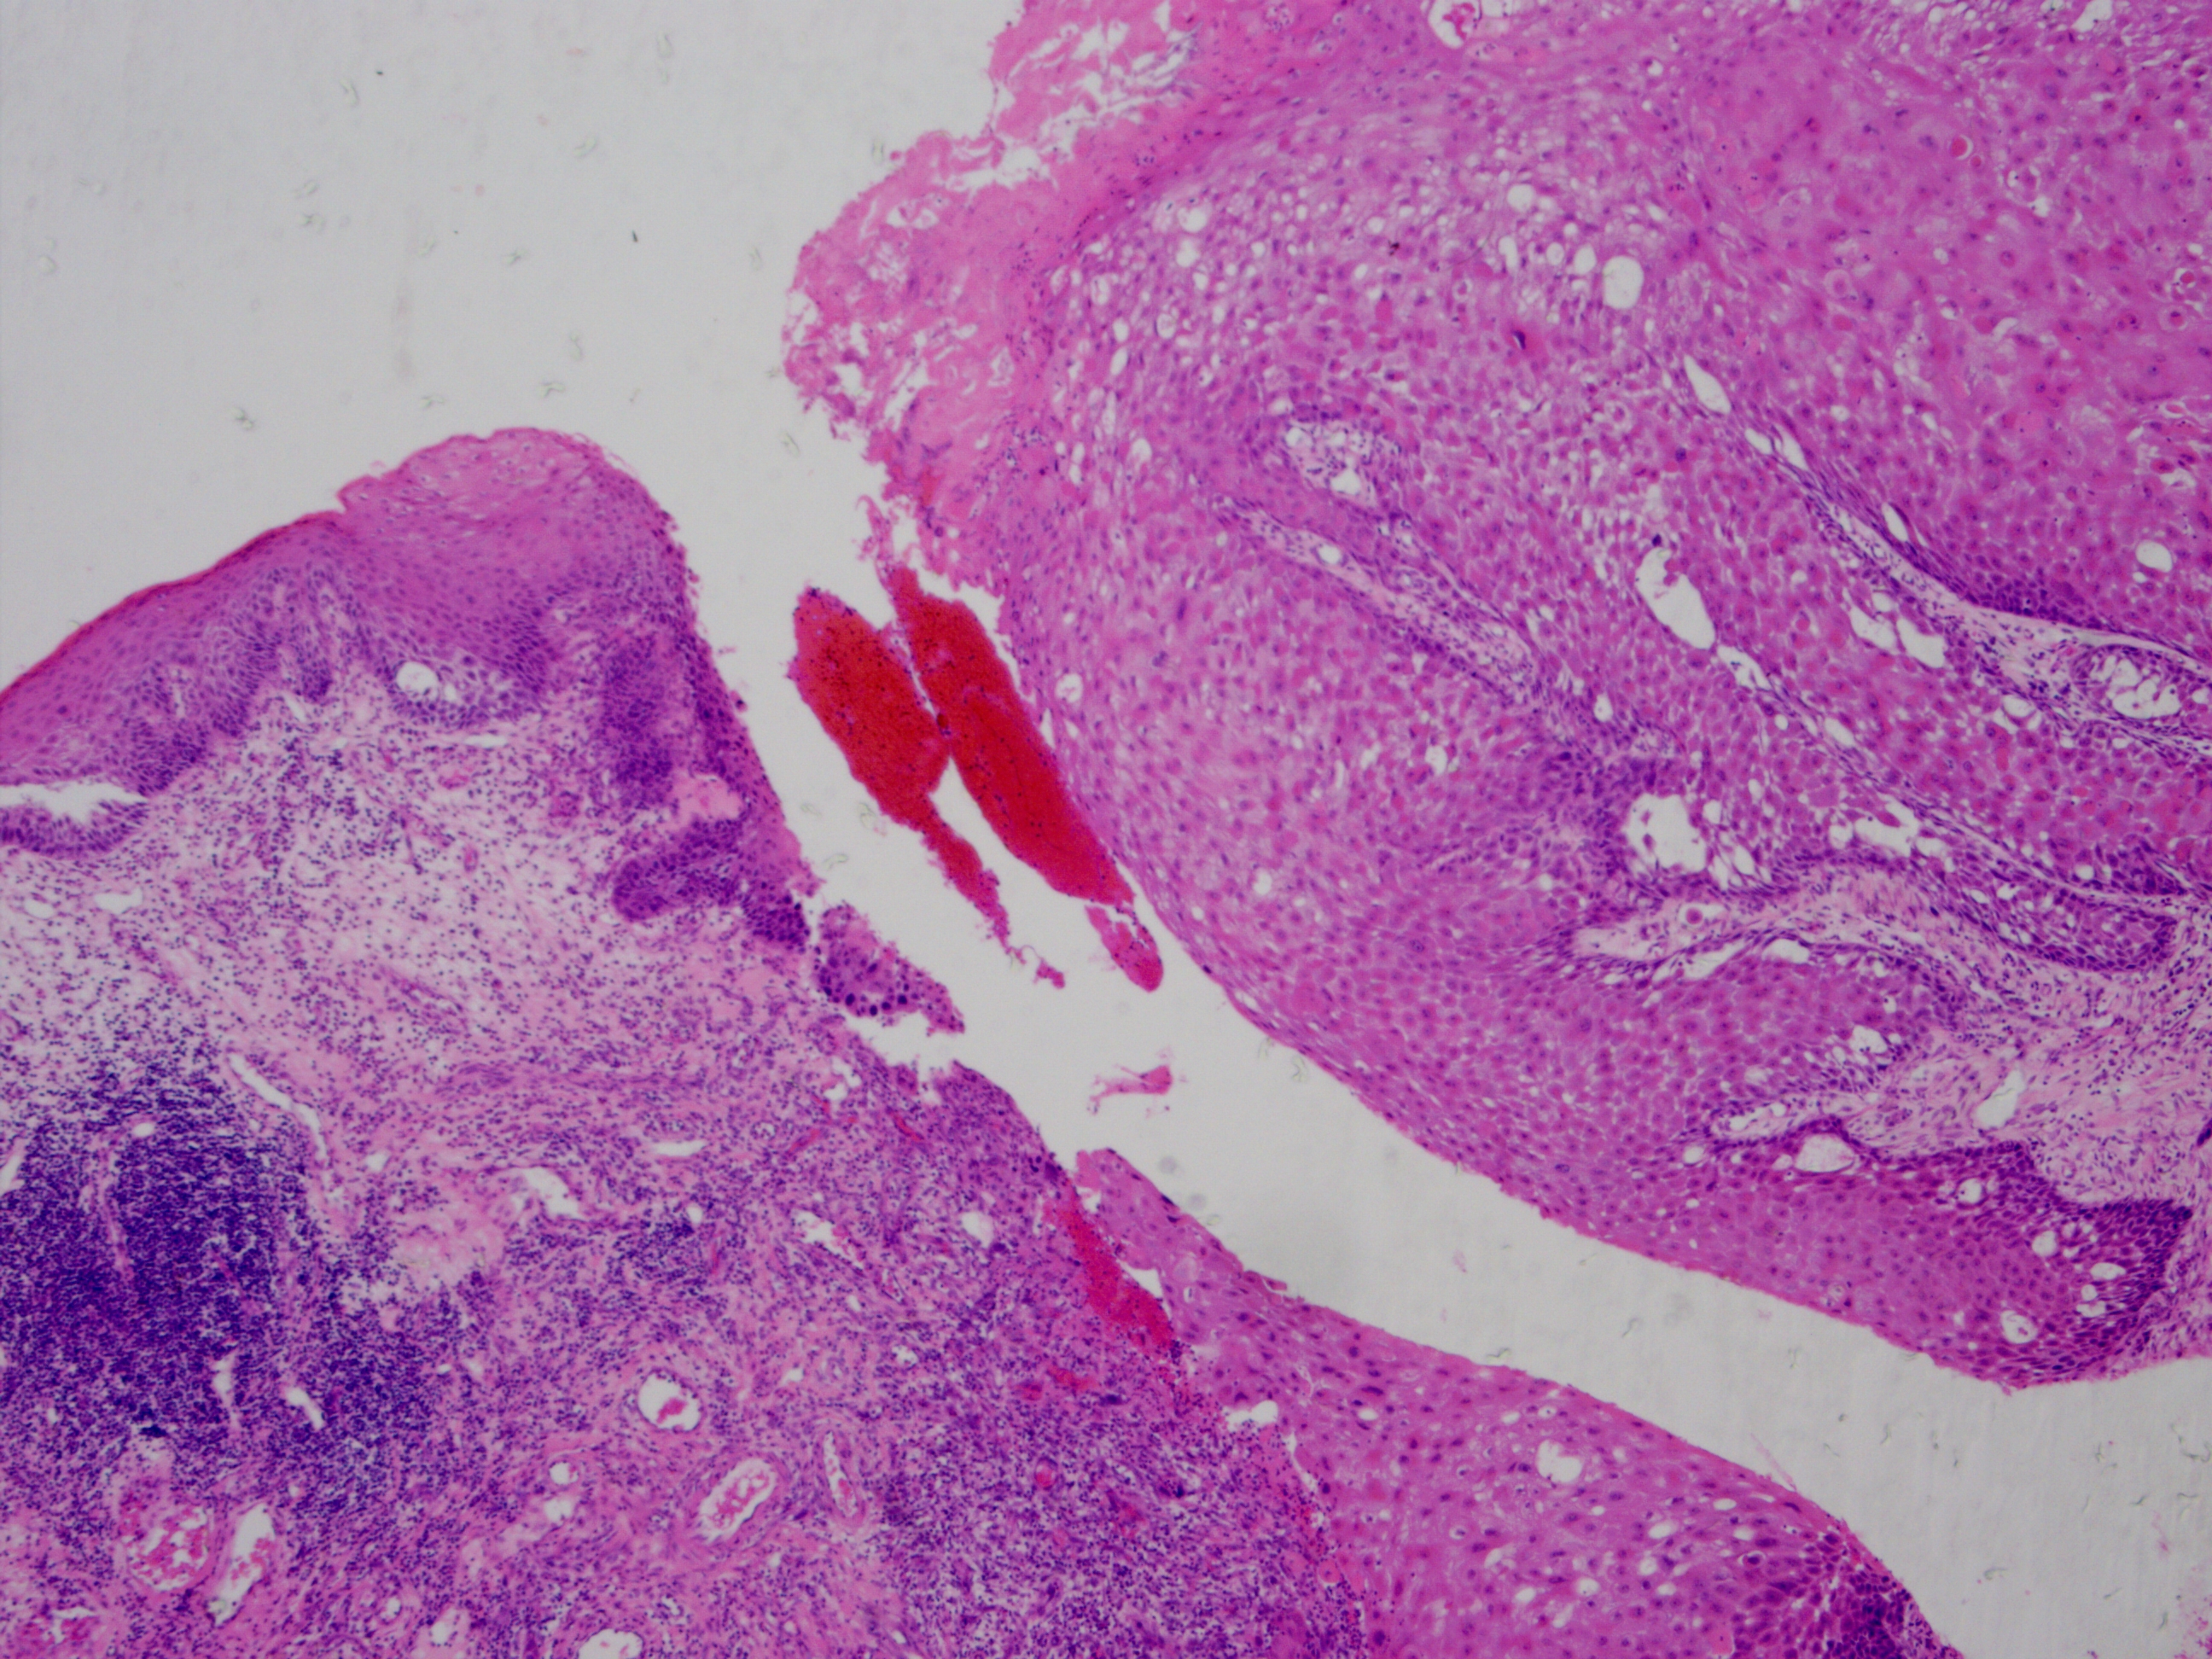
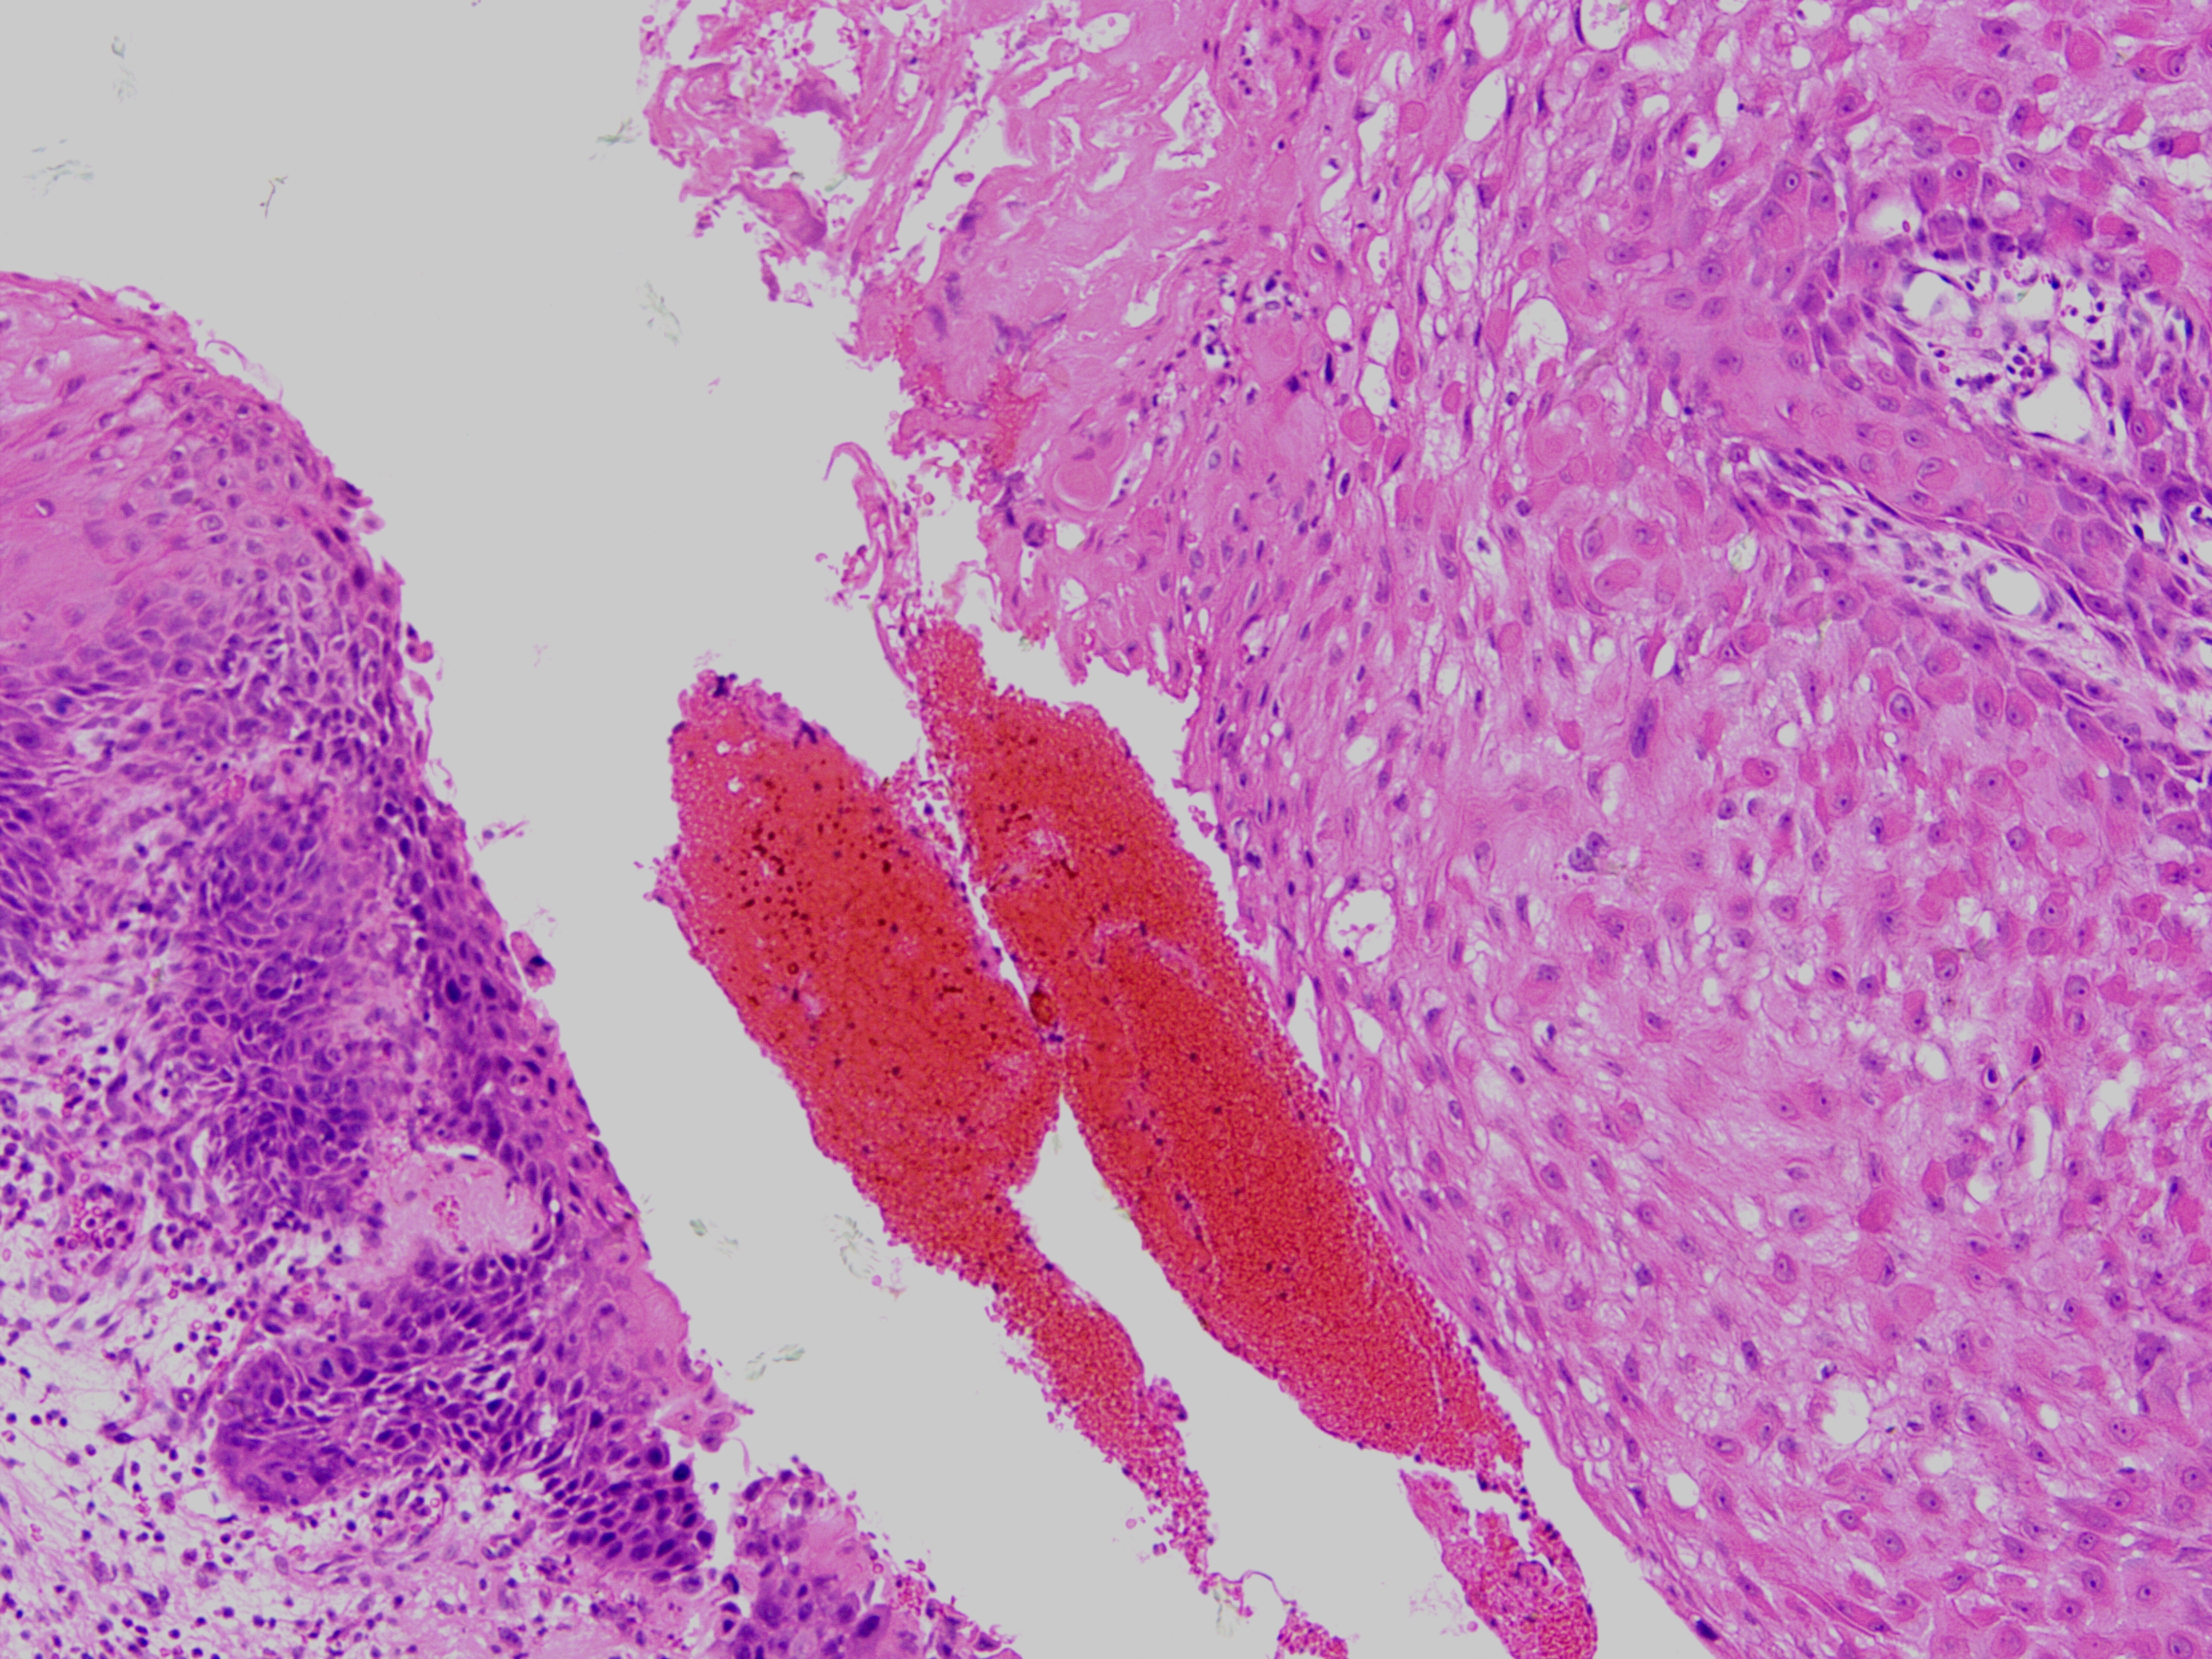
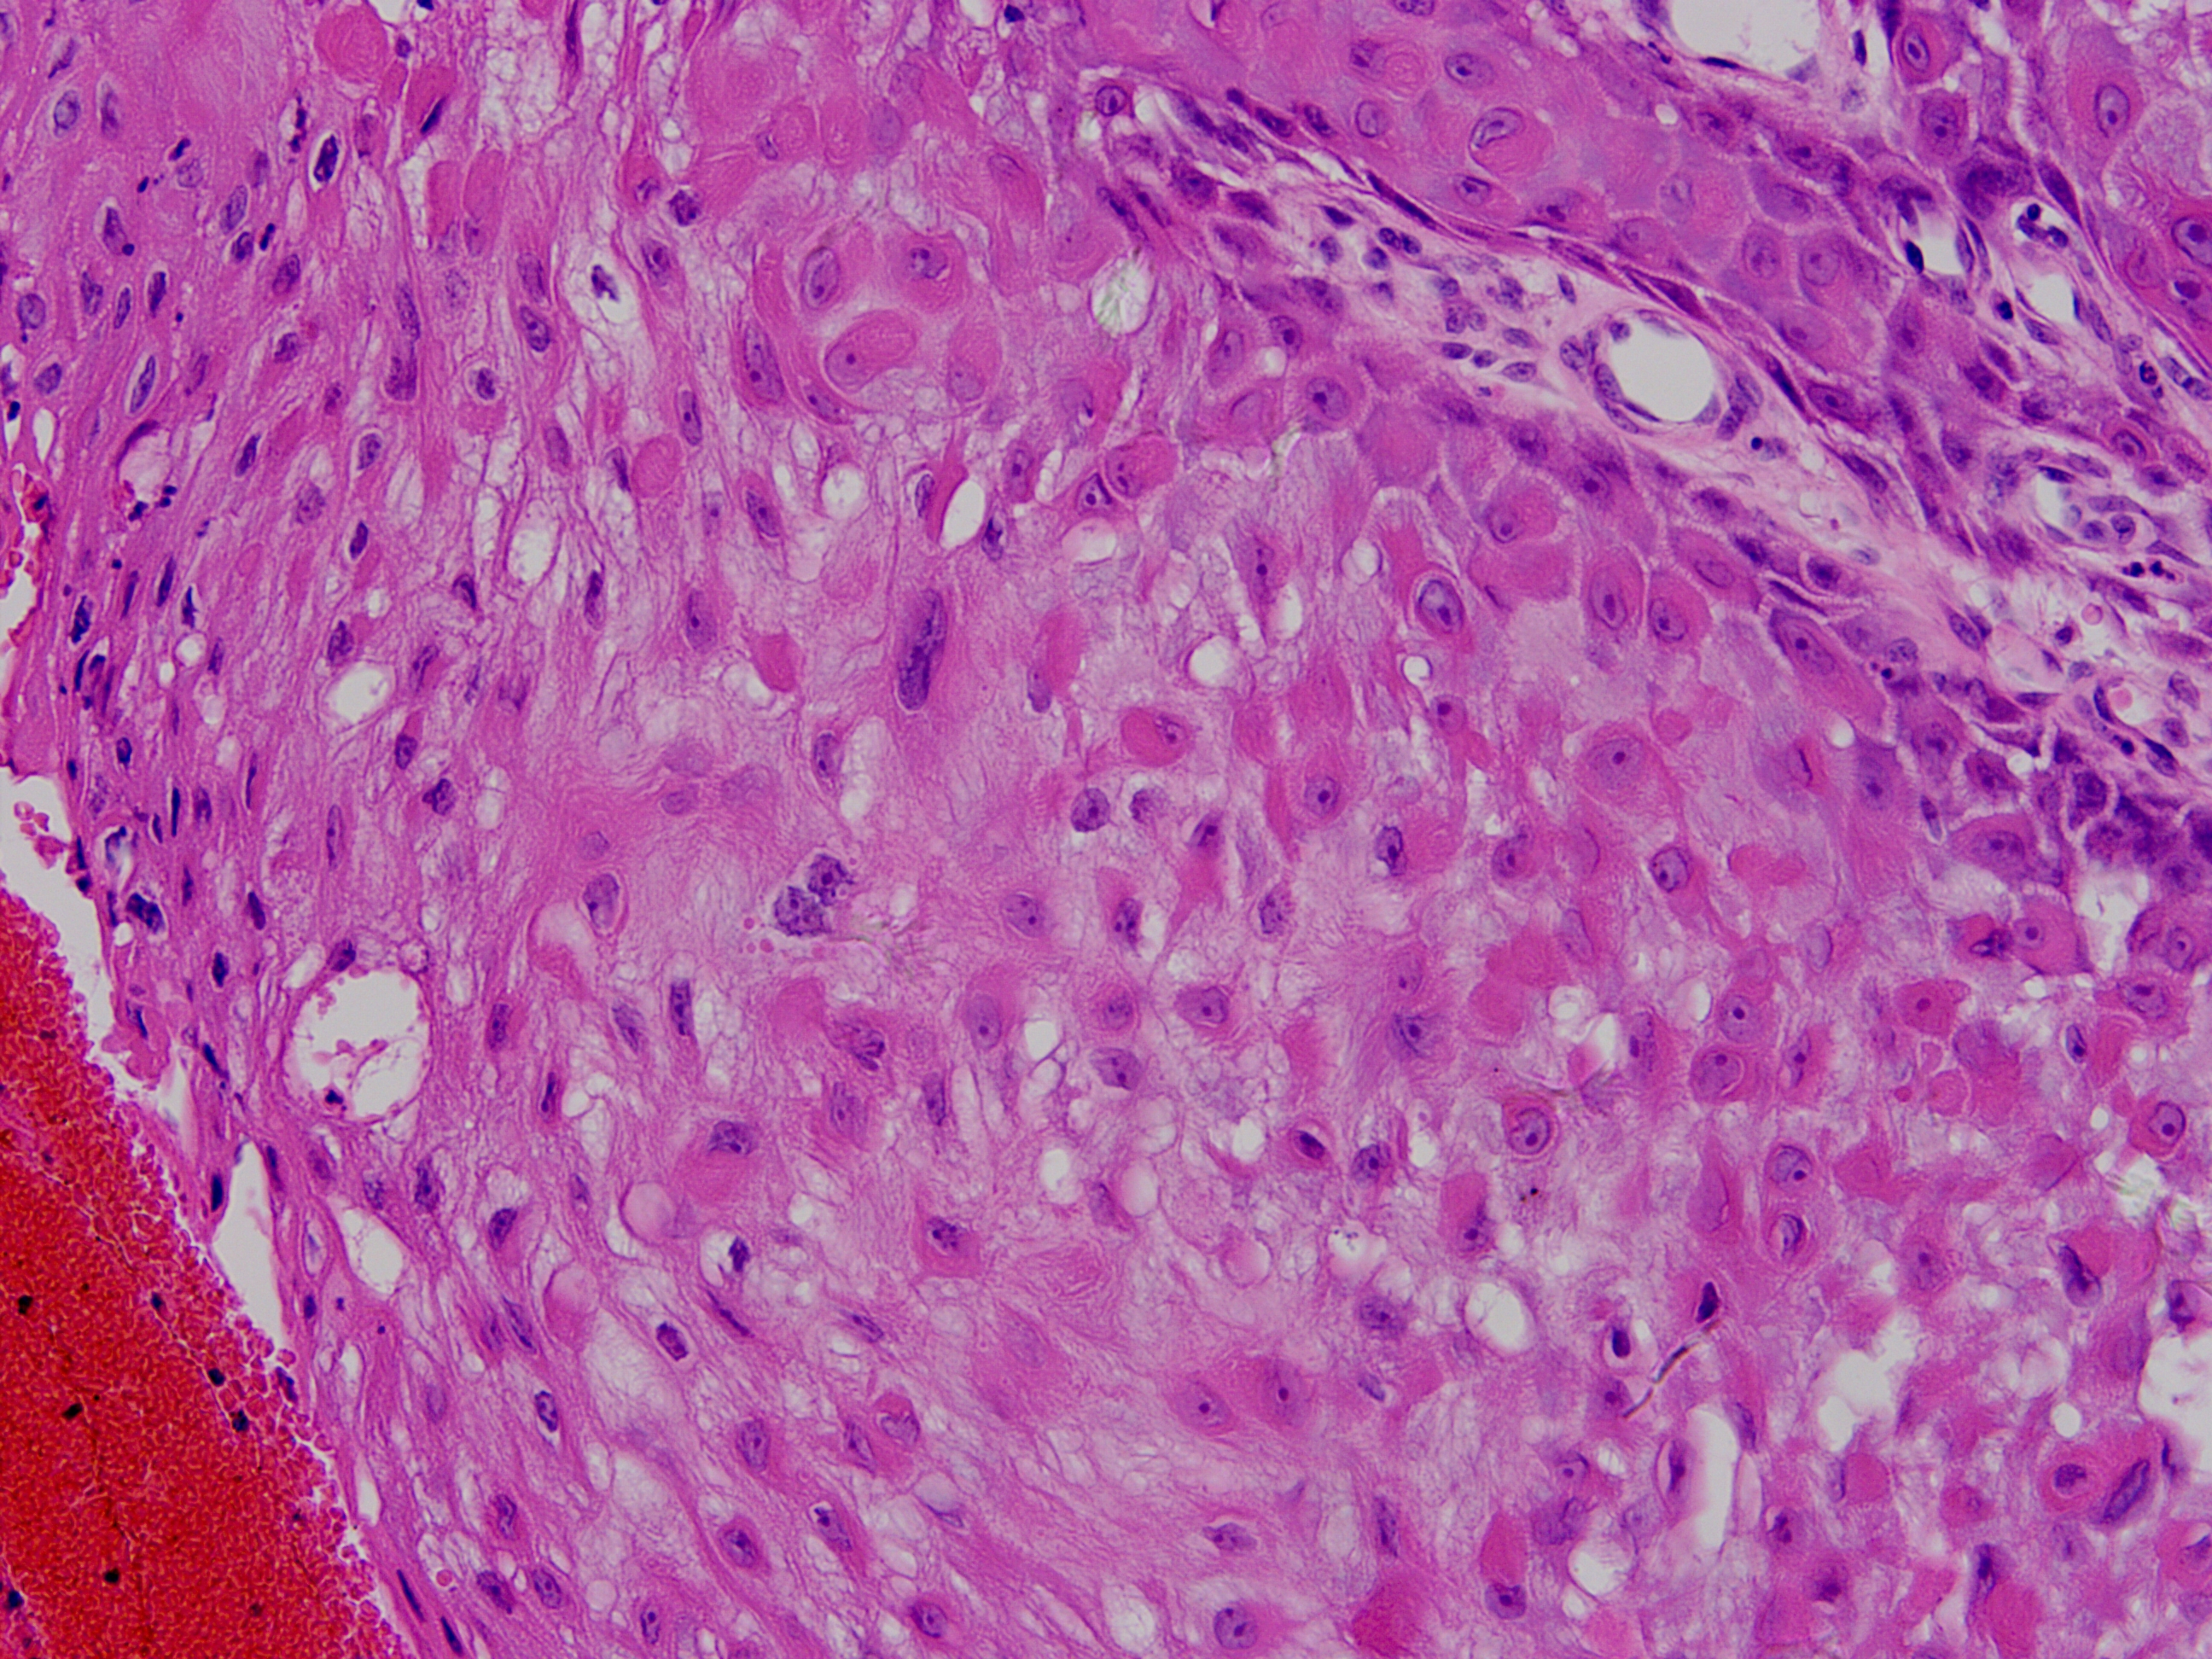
H&E-stained tissue from a patient who had surgery for a lesion of the tongue. The photos show the tumor at ×40, ×100 and ×200, in that order.
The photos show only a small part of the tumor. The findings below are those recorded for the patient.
The tumor was diagnosed as moderately differentiated squamous cell carcinoma (G2). No evidence of perineural invasion, vascular invasion or regional lymph node metastasis is recorded. The record gives the resection margin as negative.